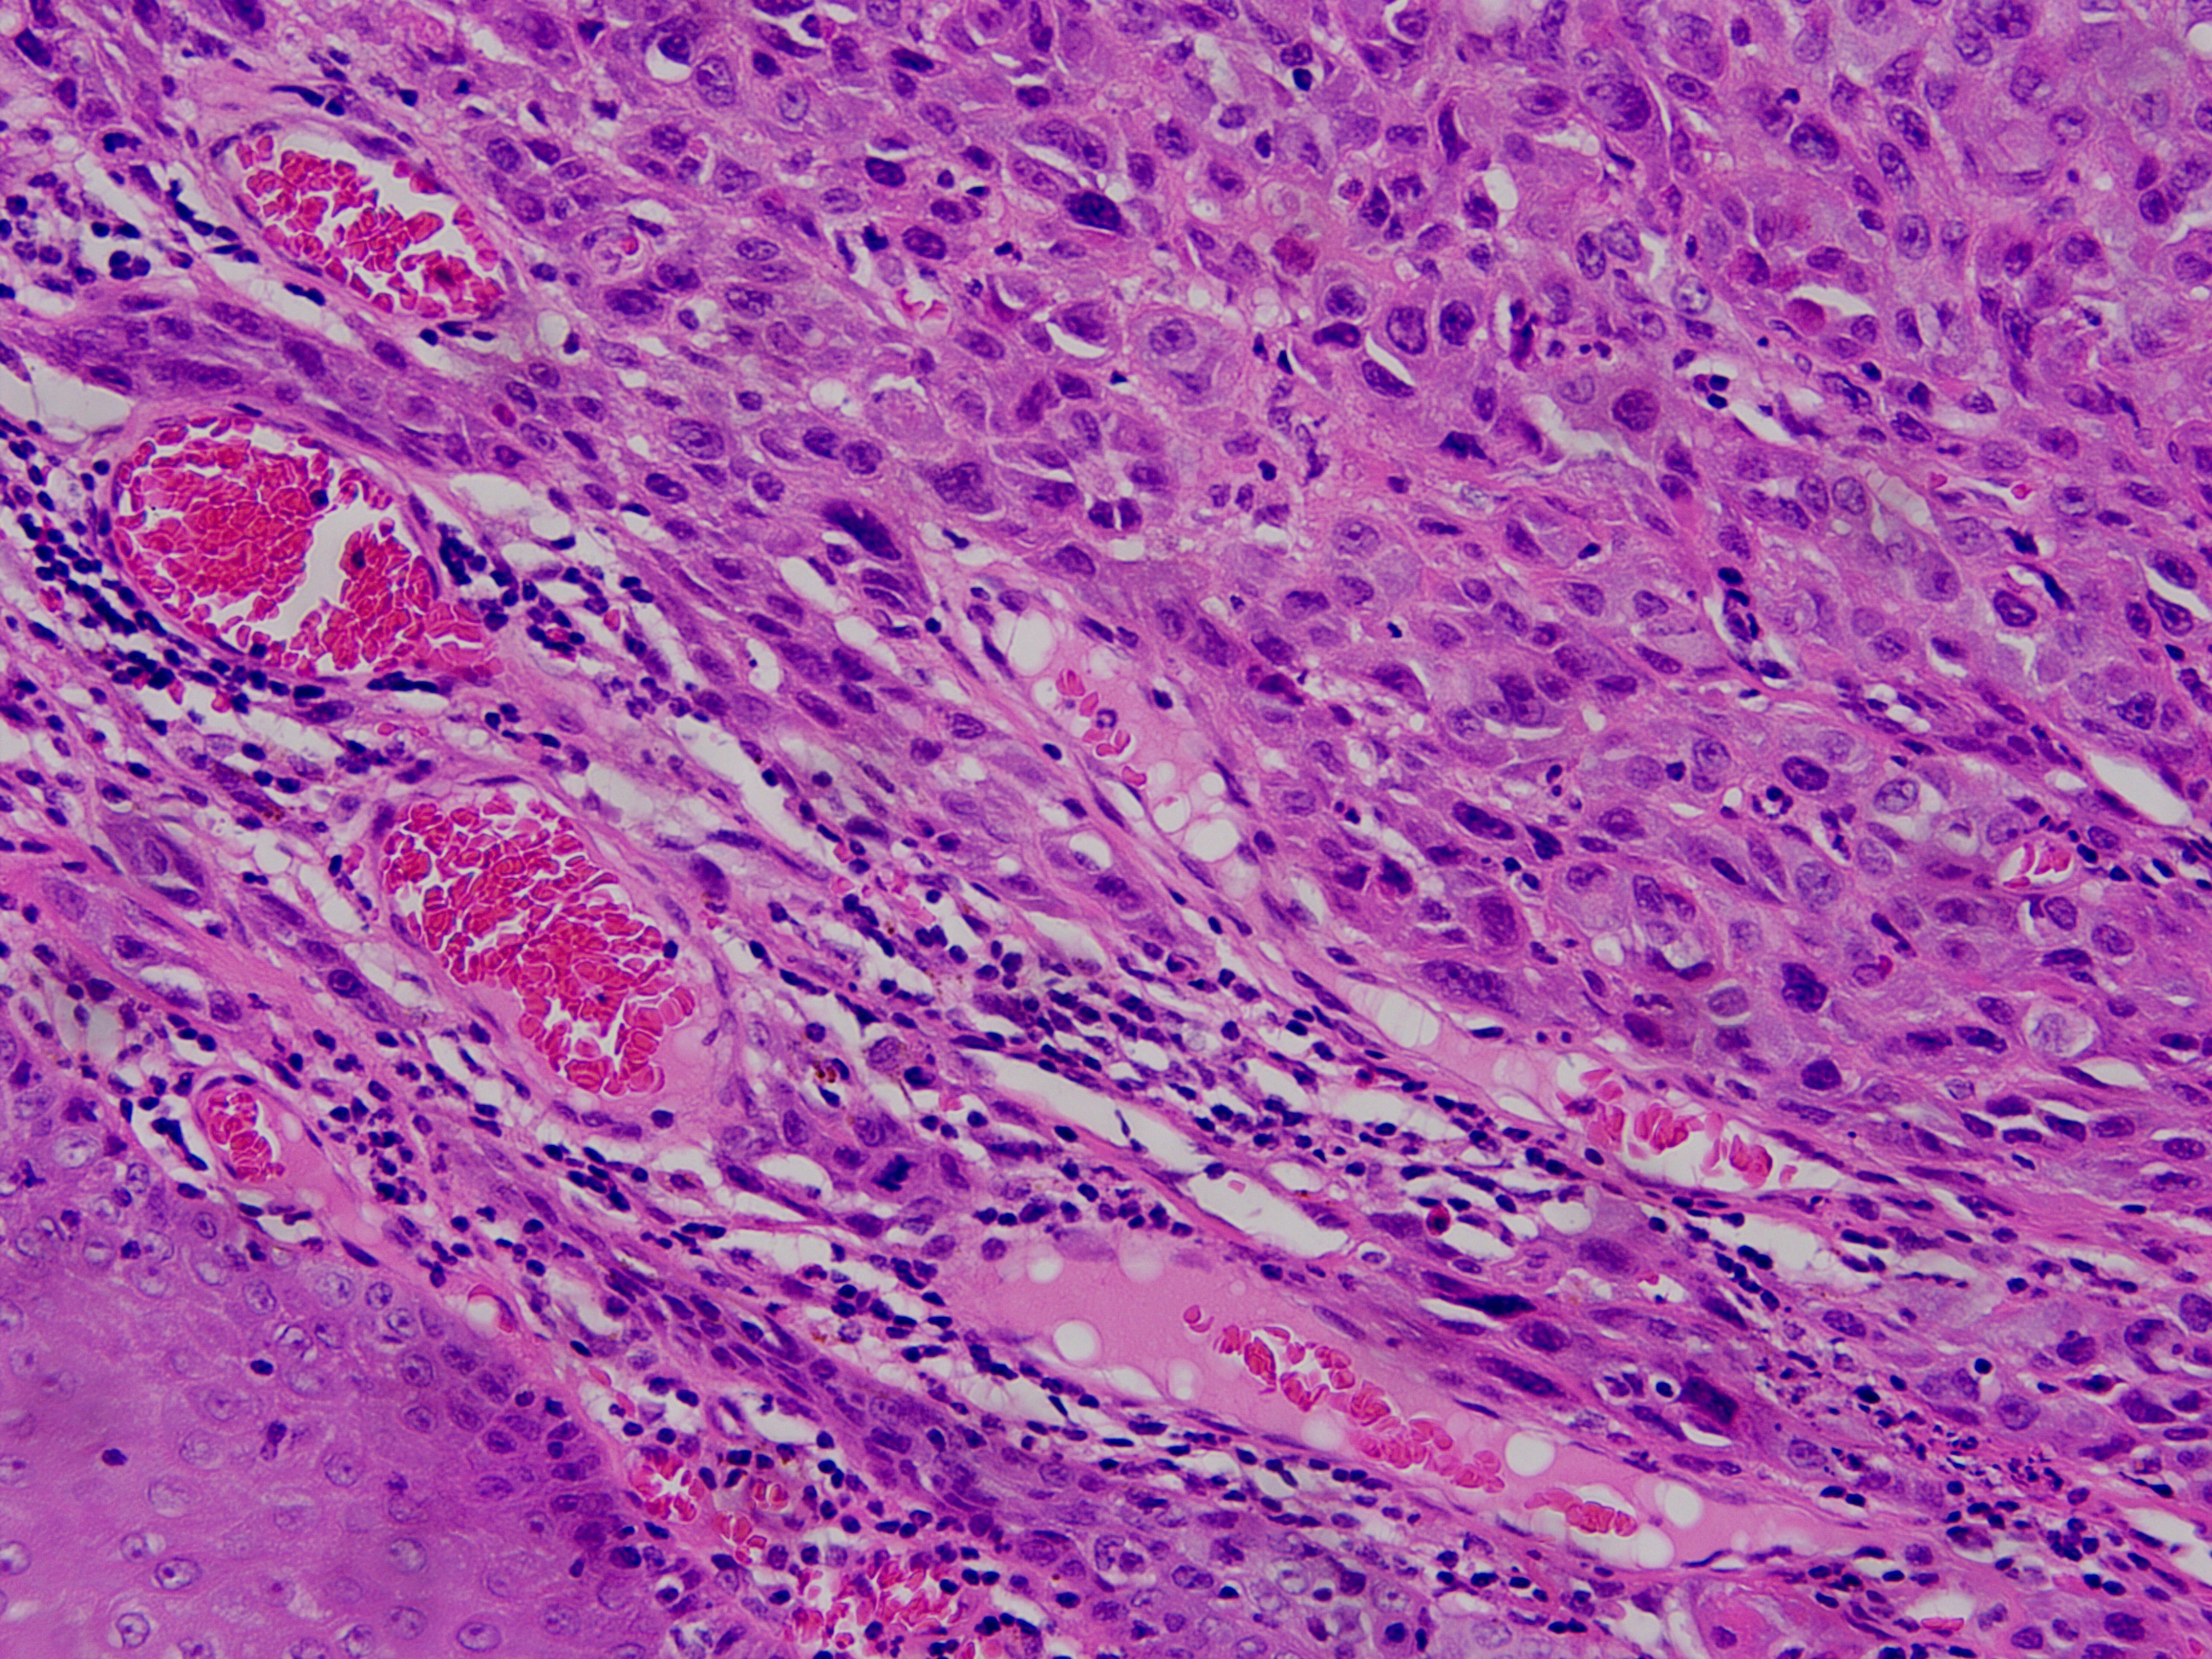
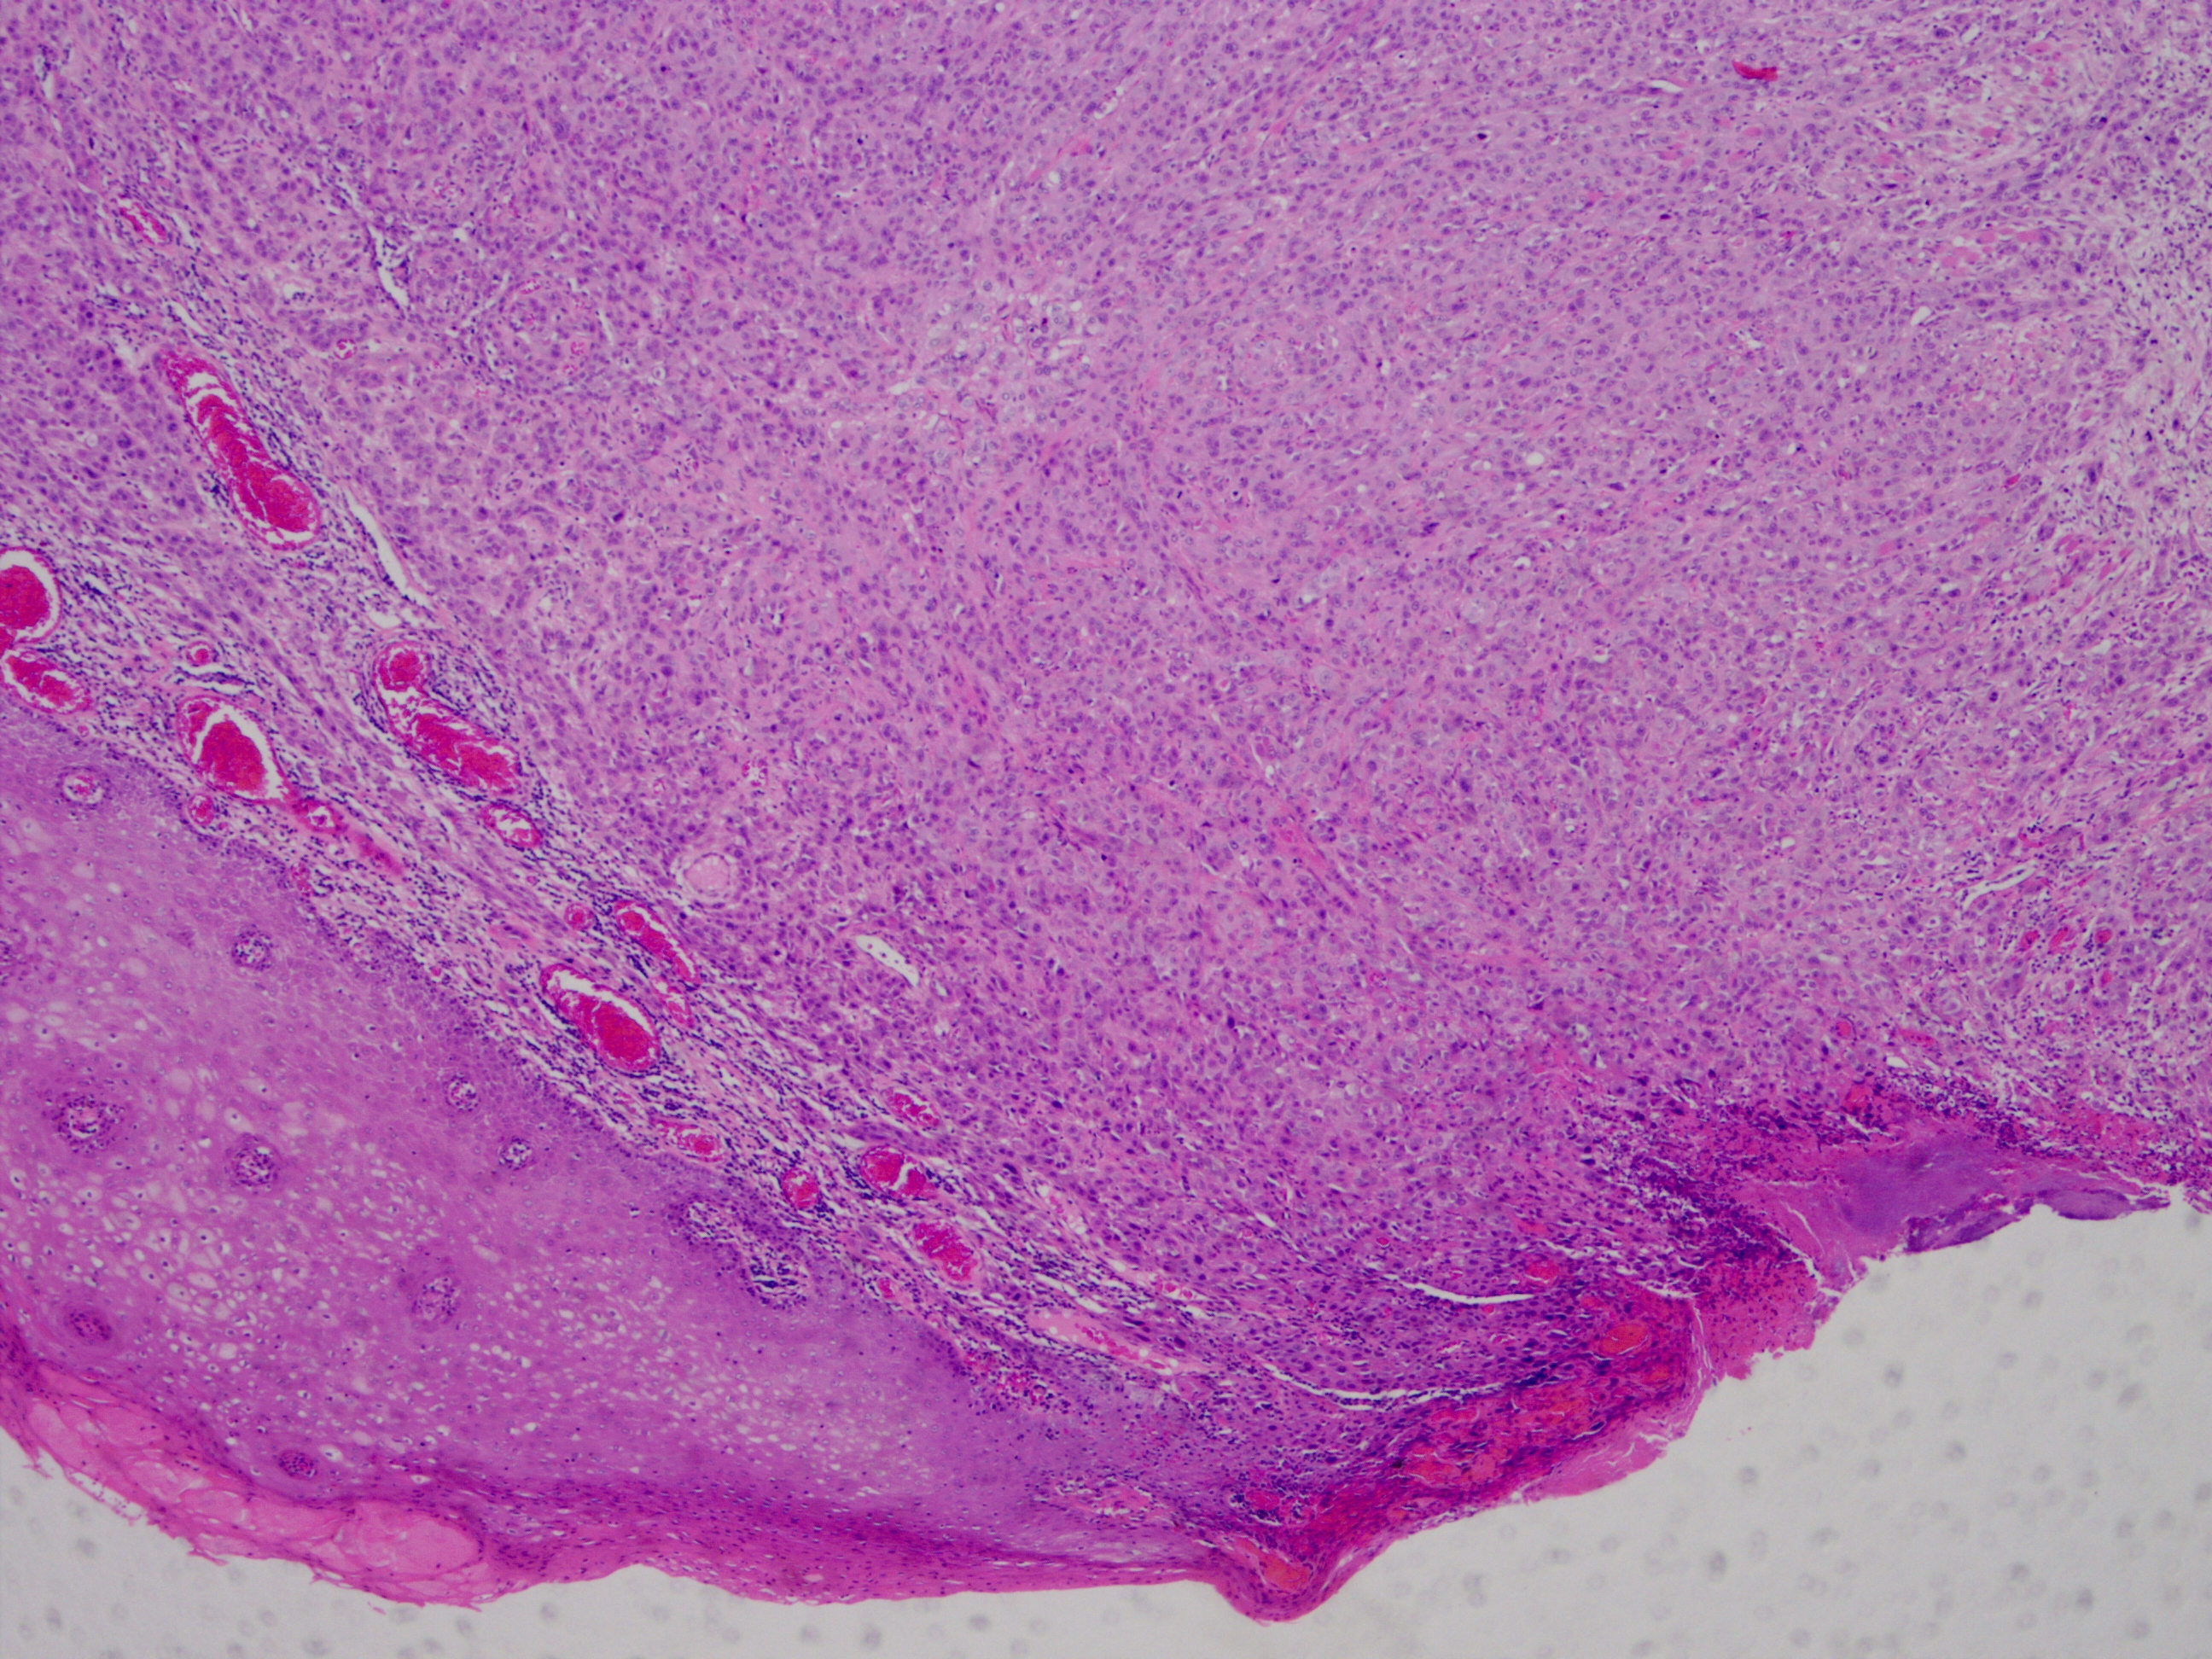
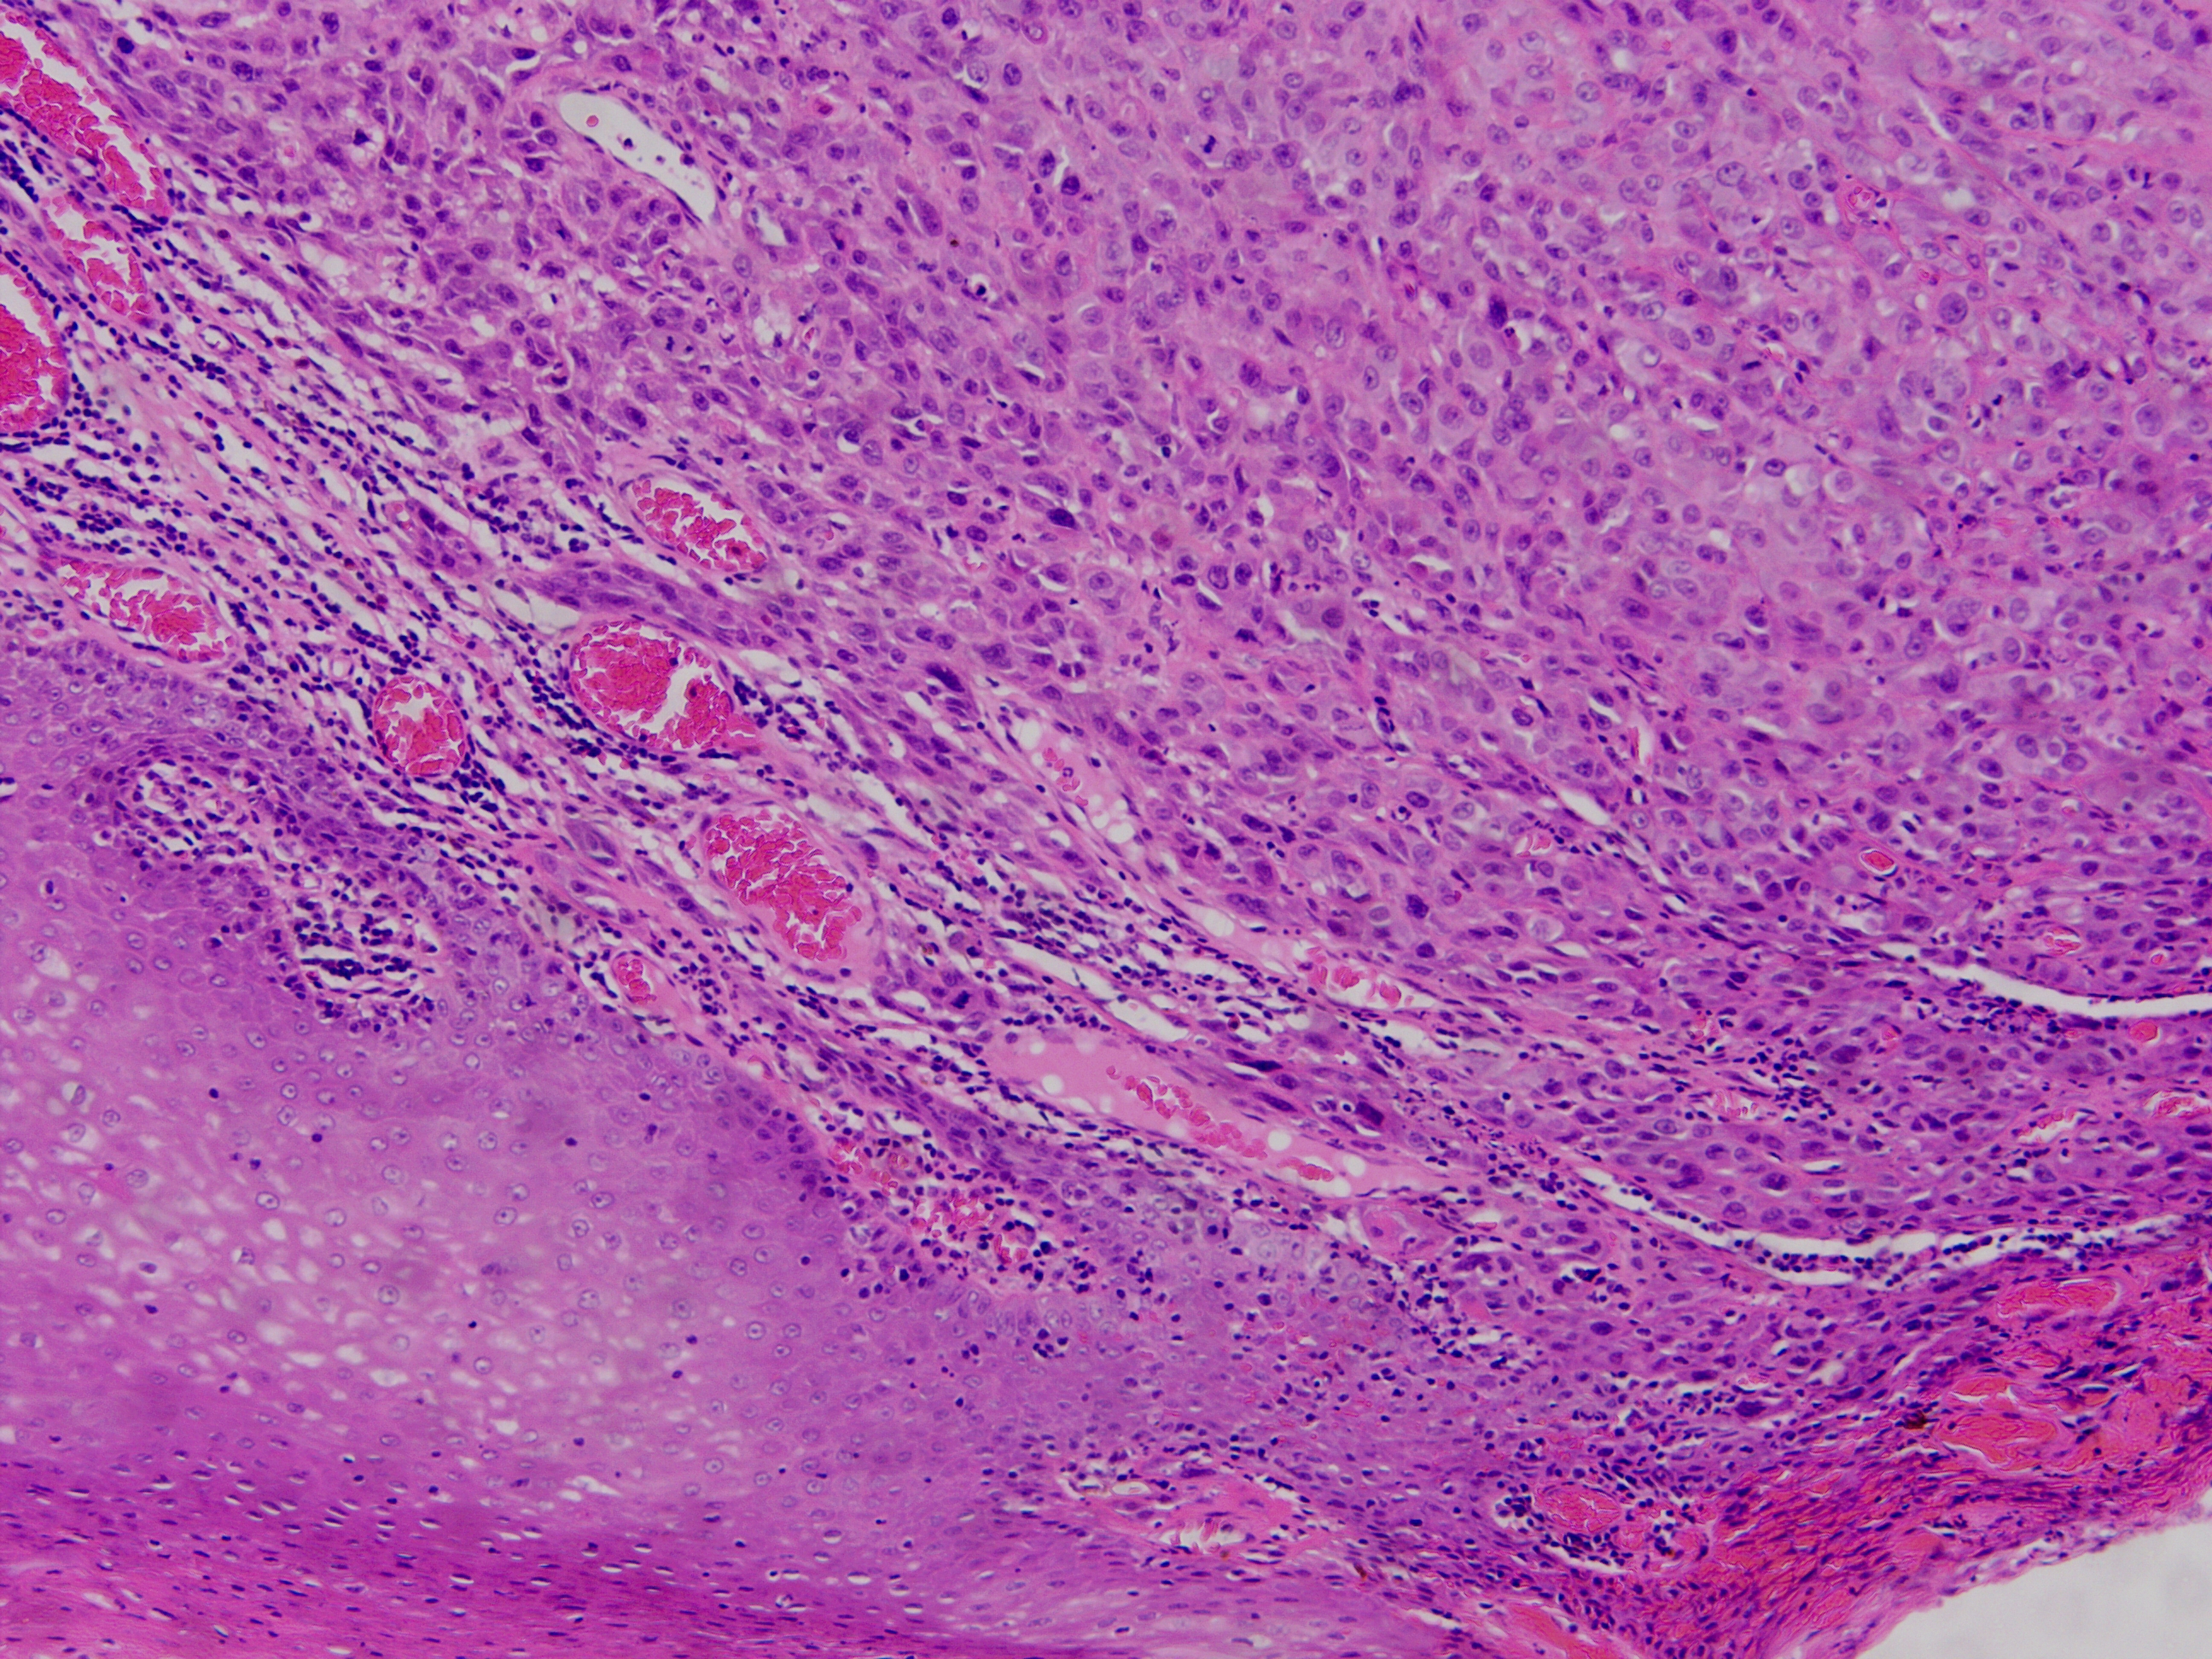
Light microscopy, hematoxylin and eosin stain, tissue from the tongue. In view is the lesion at ×200, ×40 and ×100, in that order.
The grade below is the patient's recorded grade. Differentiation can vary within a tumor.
The diagnosis is poorly differentiated squamous cell carcinoma (G3).